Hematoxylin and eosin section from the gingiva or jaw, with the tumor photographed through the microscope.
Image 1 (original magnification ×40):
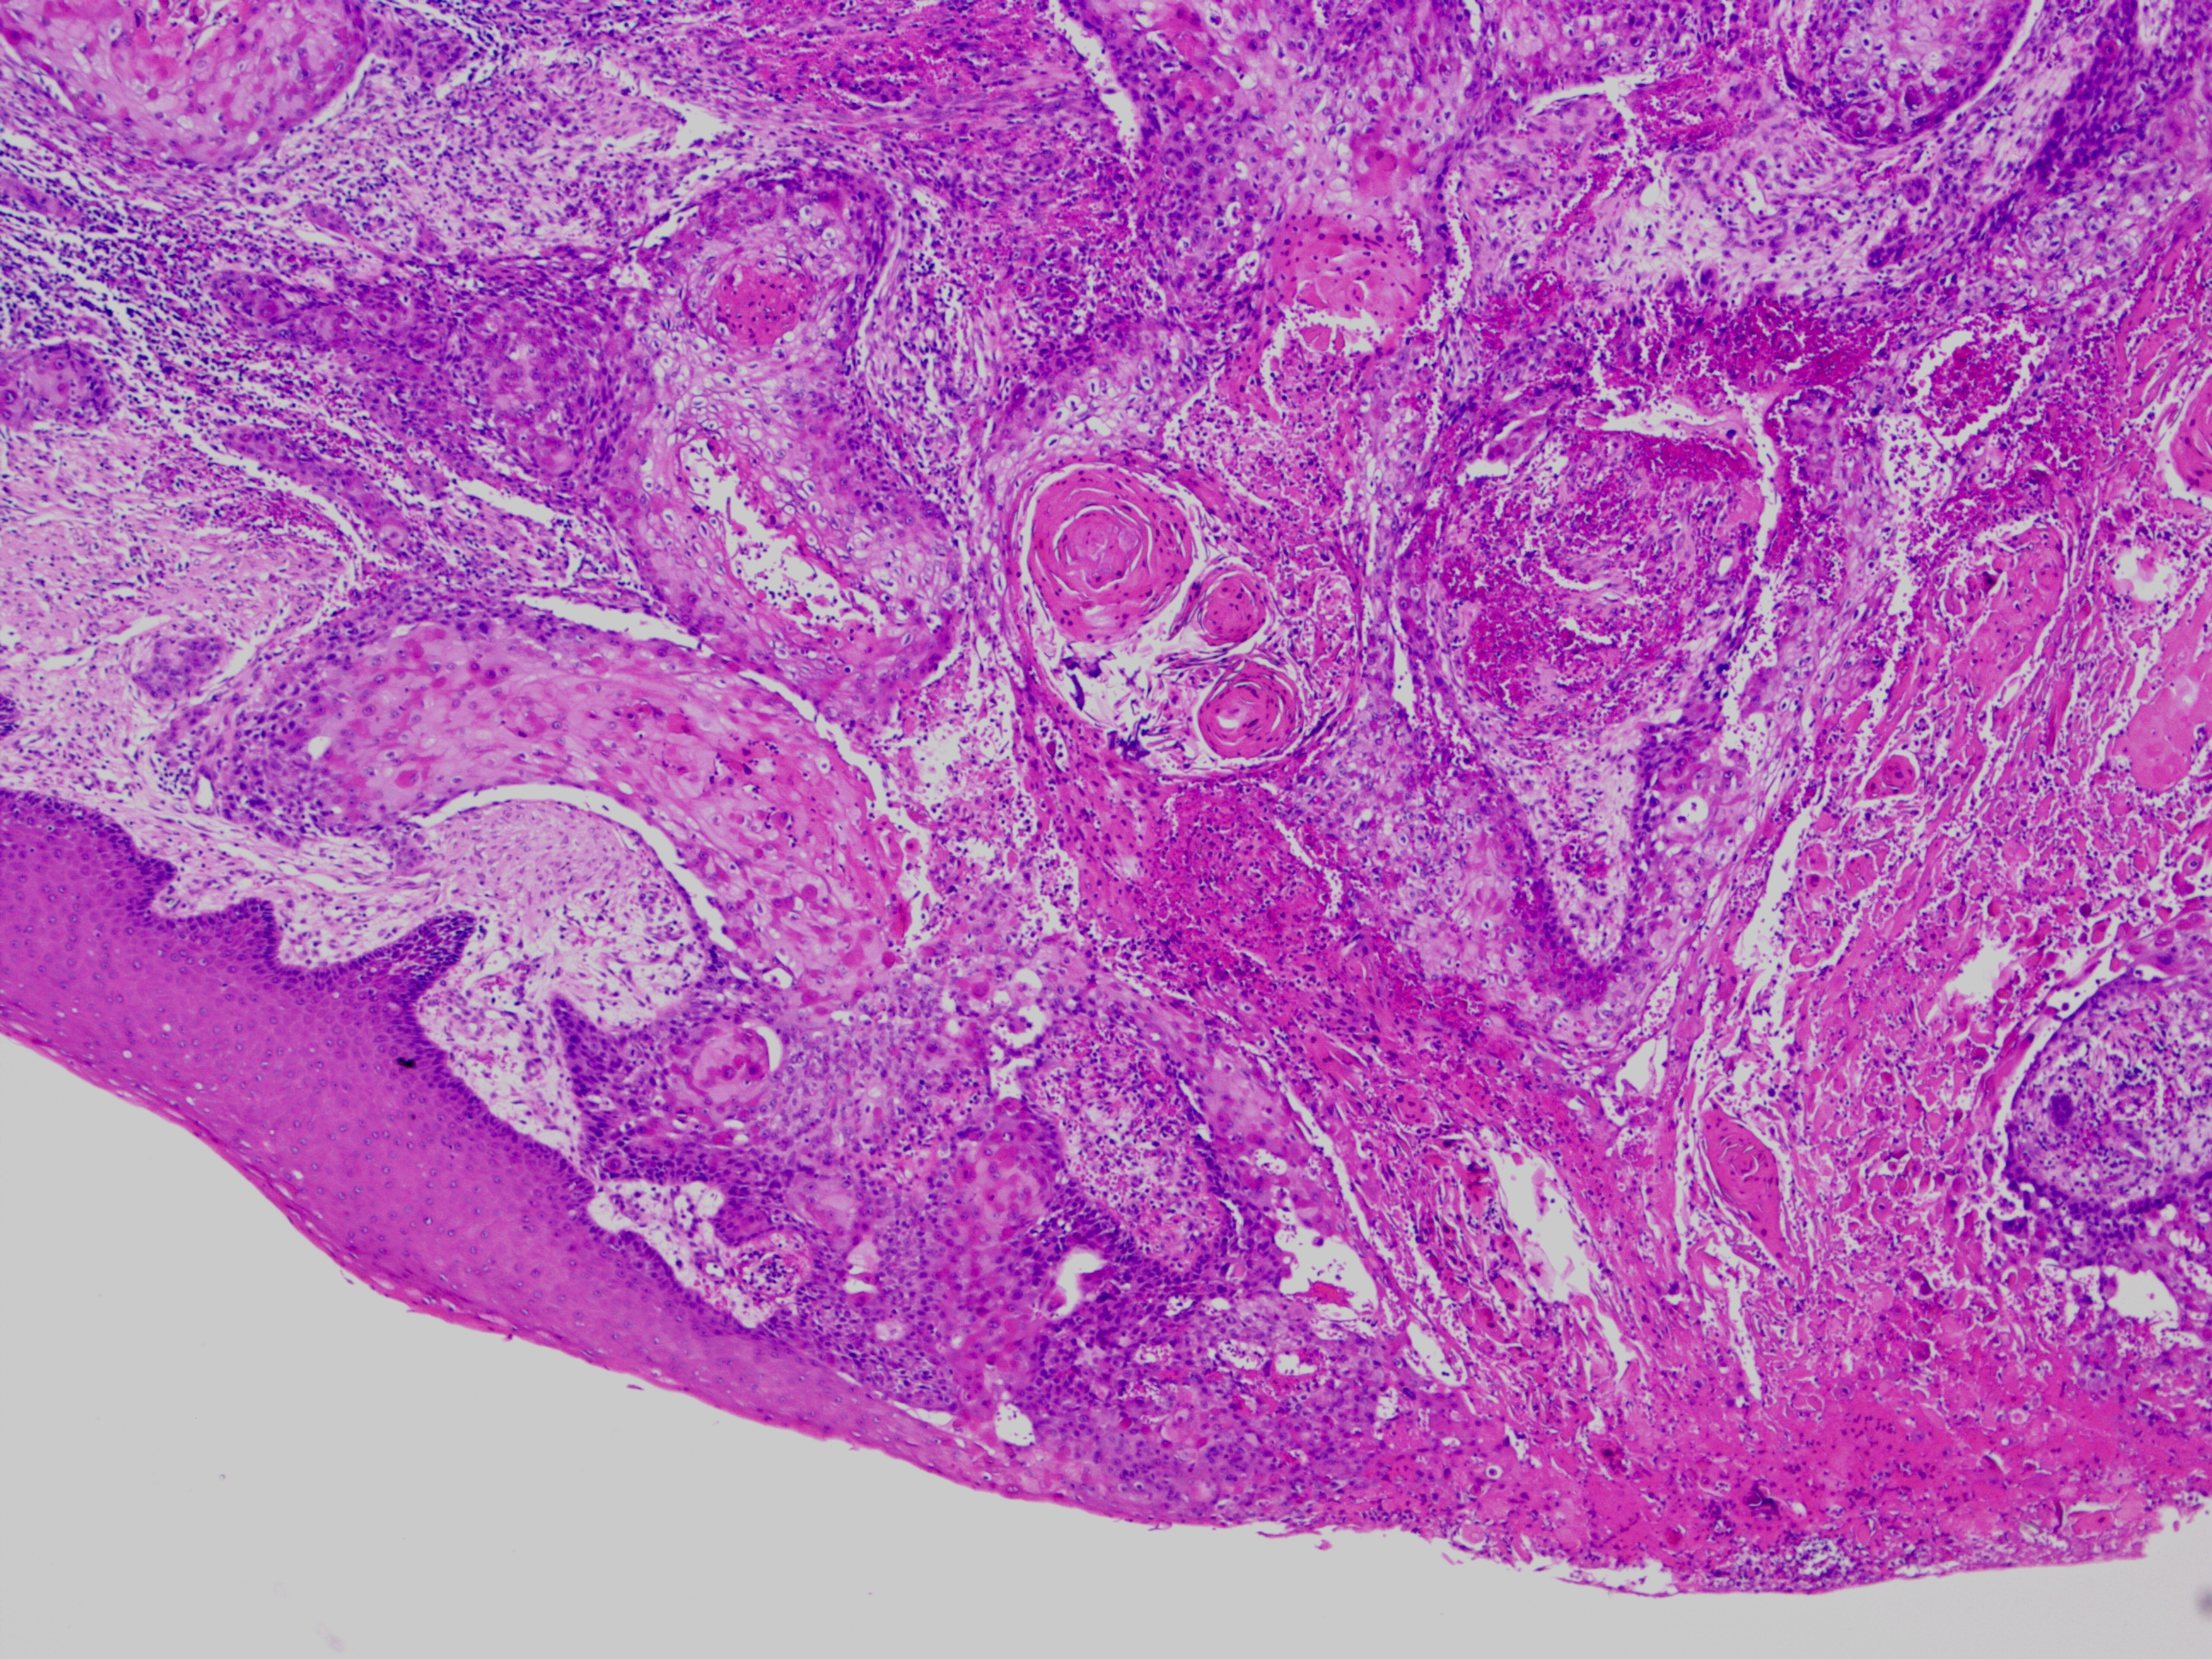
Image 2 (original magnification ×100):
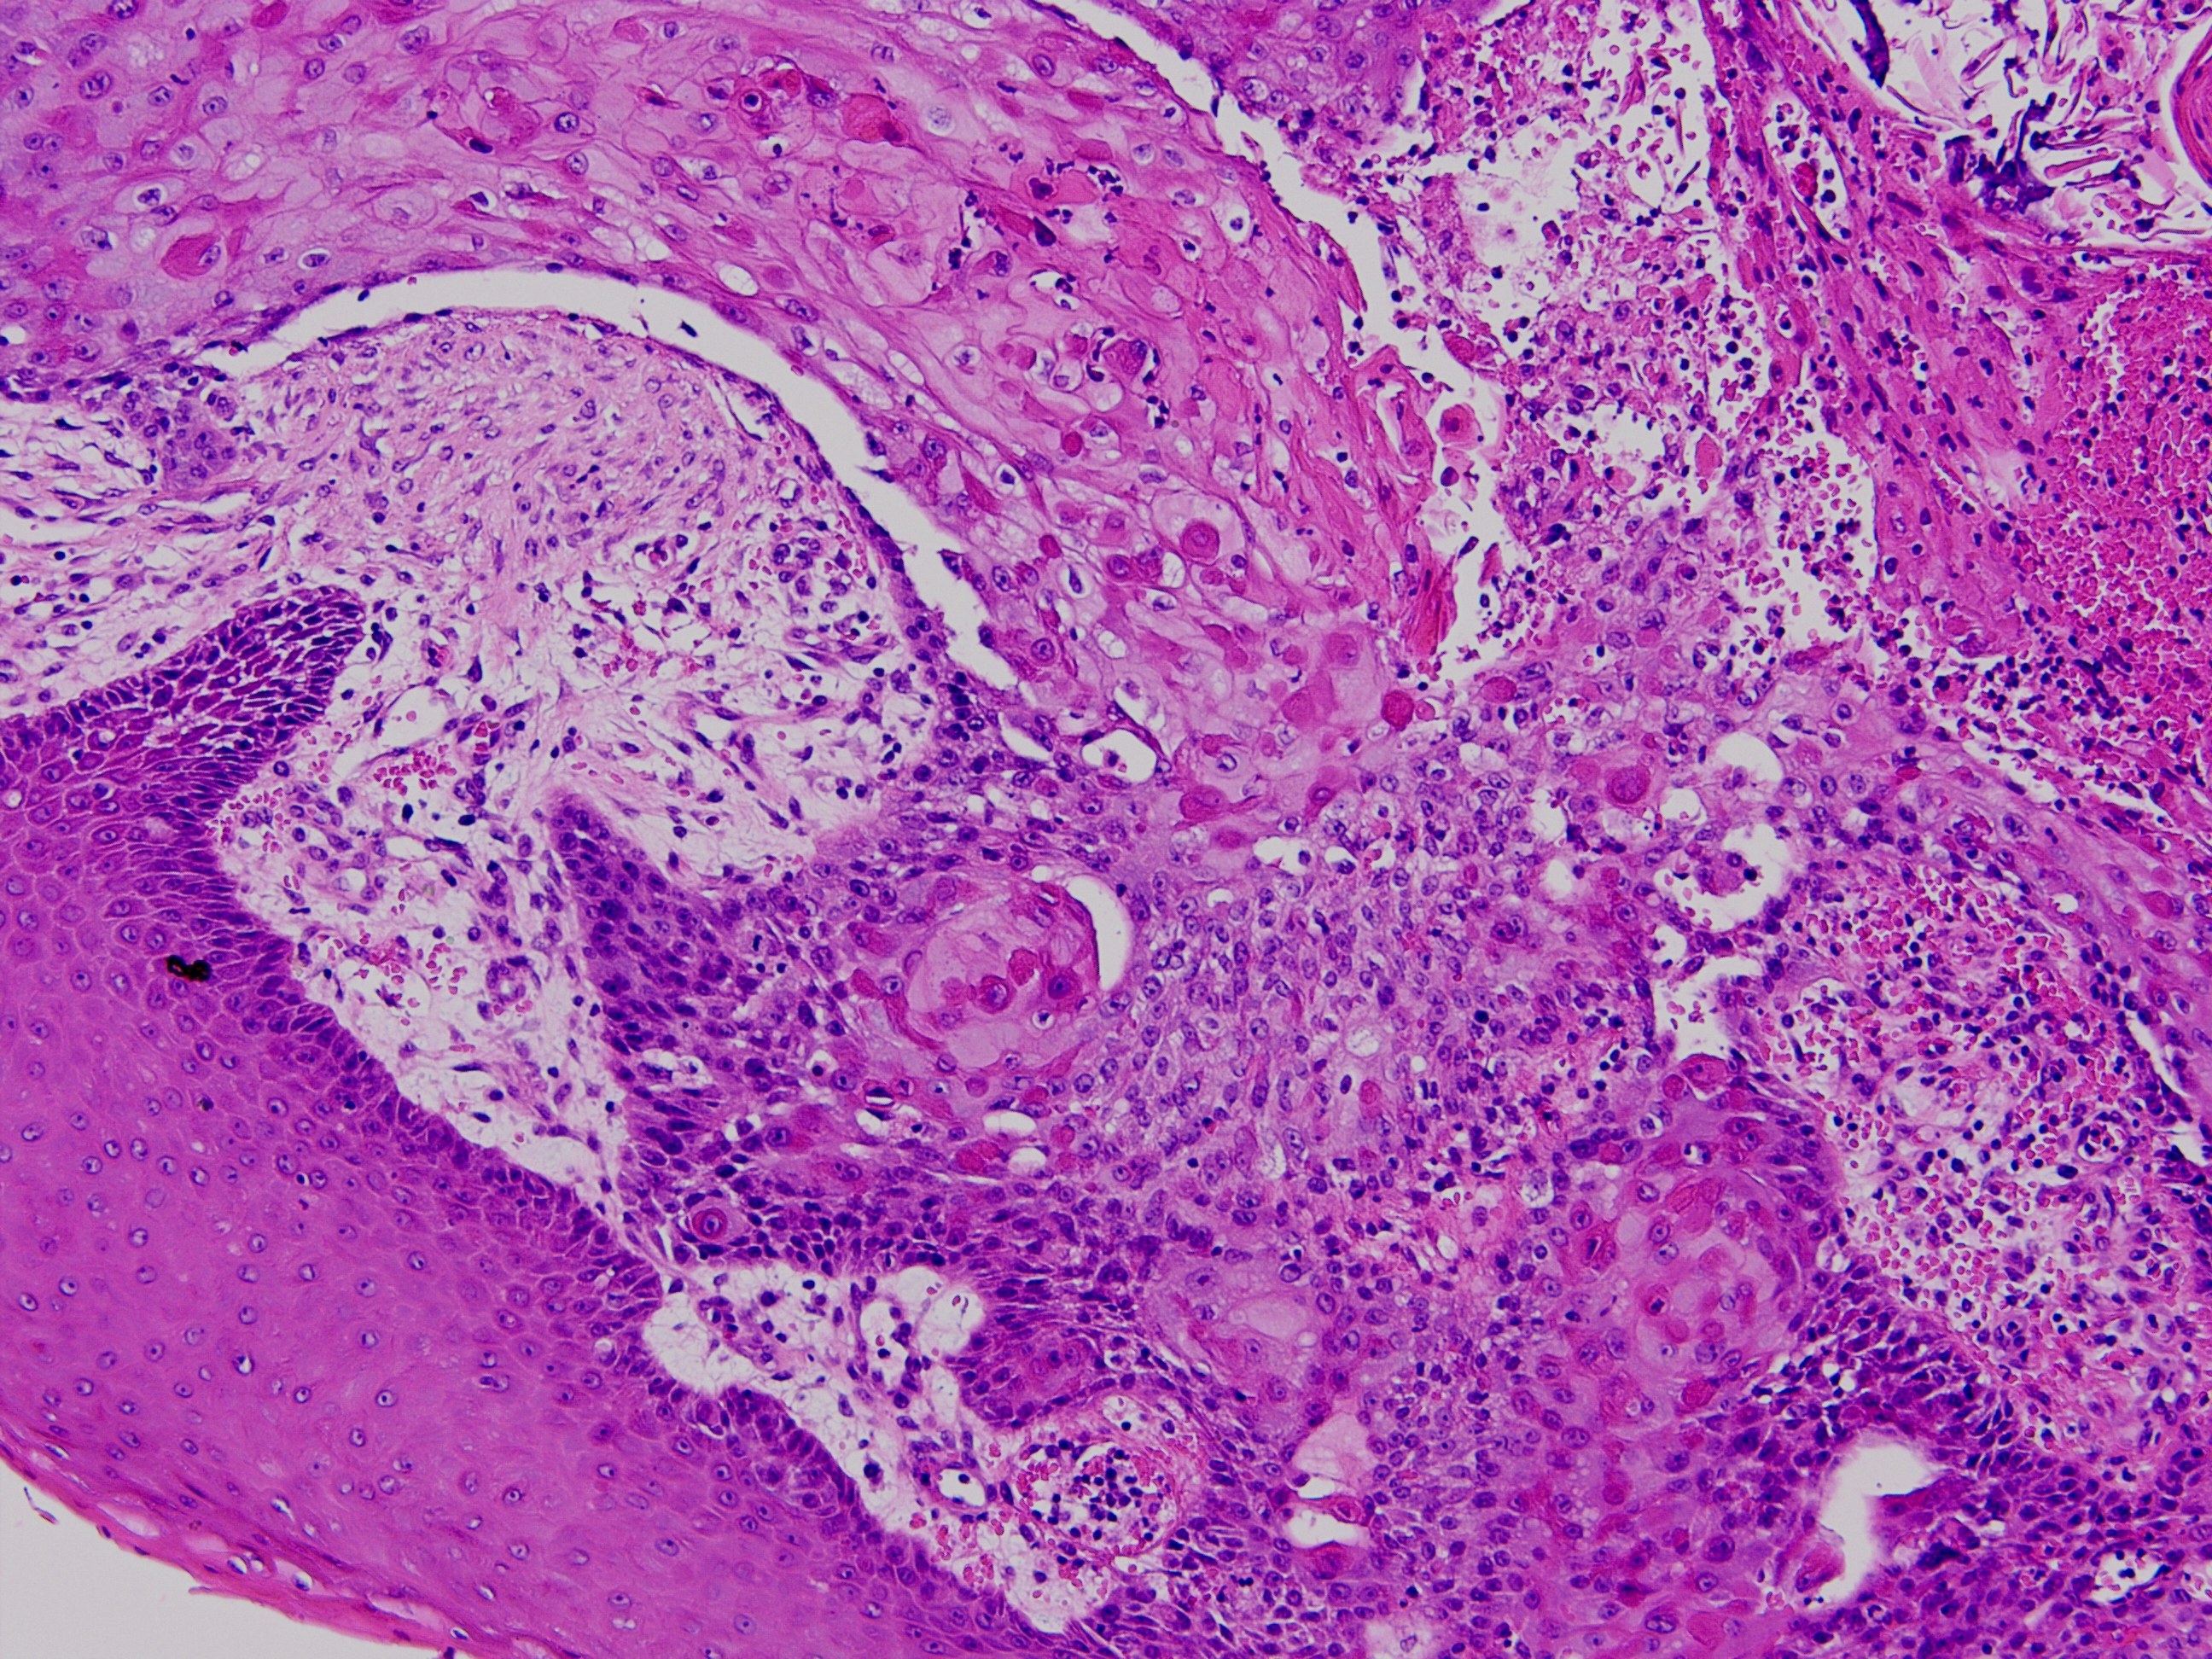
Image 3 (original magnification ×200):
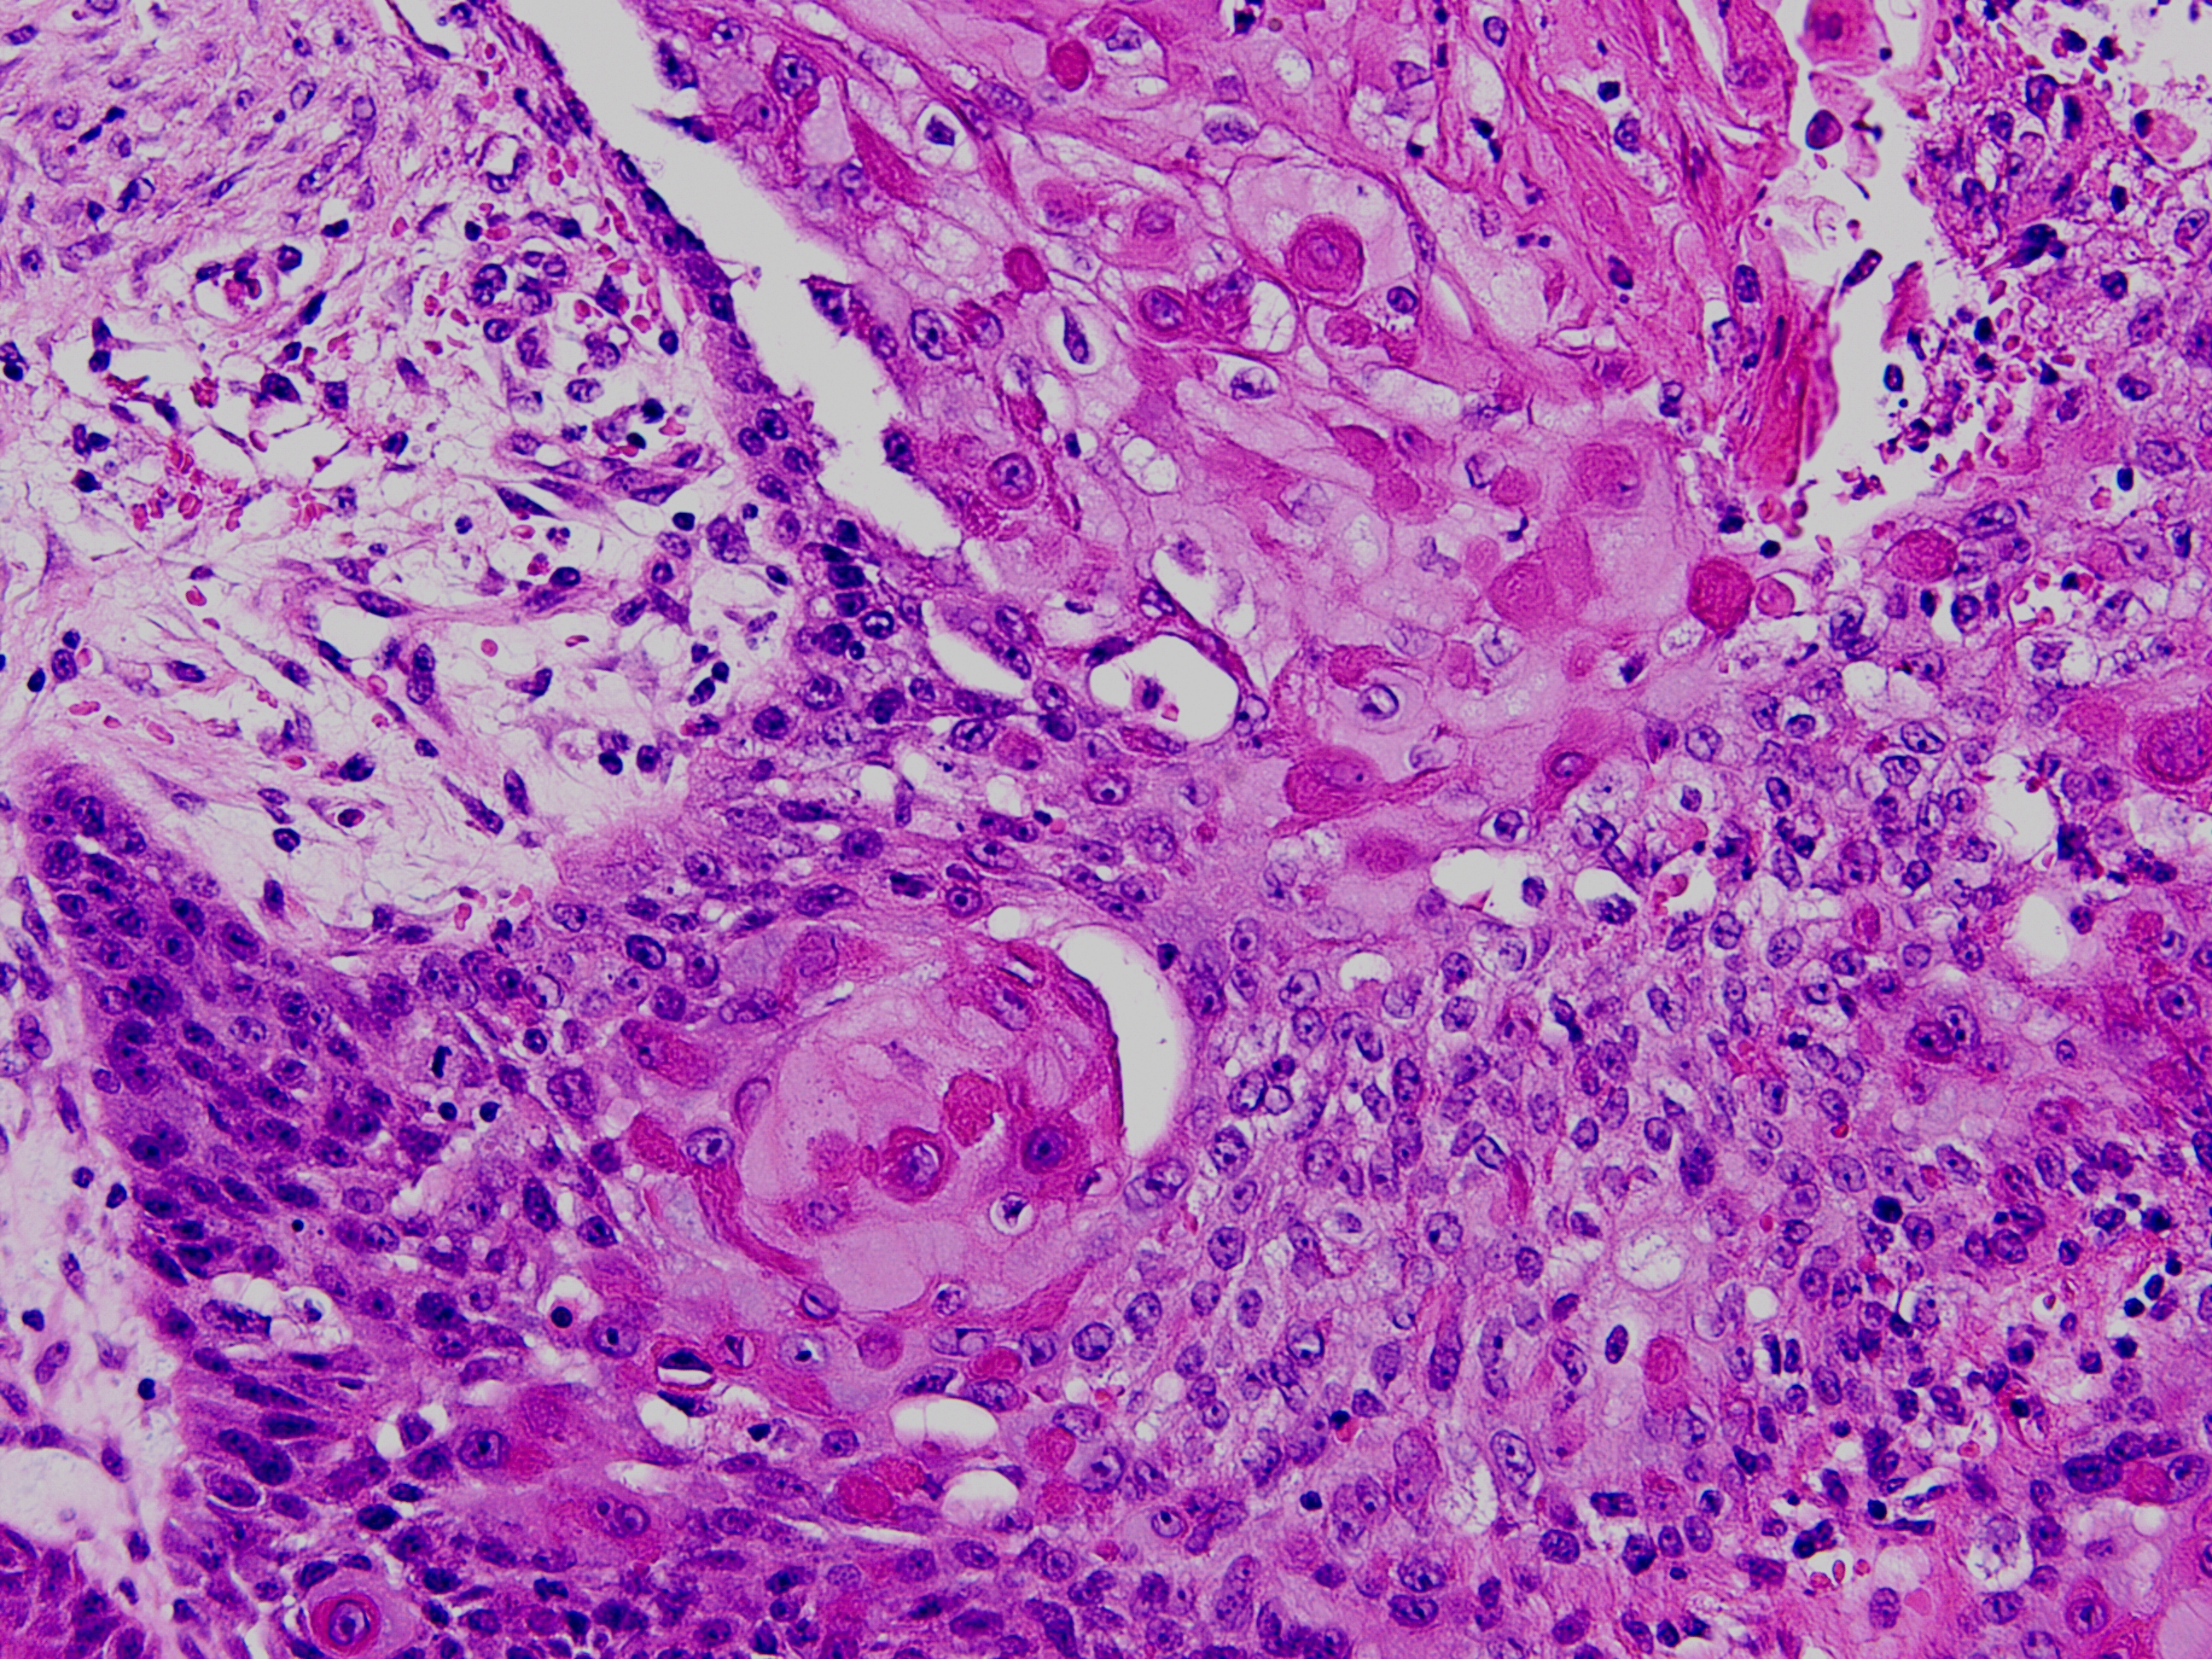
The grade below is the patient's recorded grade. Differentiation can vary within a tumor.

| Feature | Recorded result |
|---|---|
| Diagnosis | squamous cell carcinoma |
| Tumor differentiation | moderately differentiated |